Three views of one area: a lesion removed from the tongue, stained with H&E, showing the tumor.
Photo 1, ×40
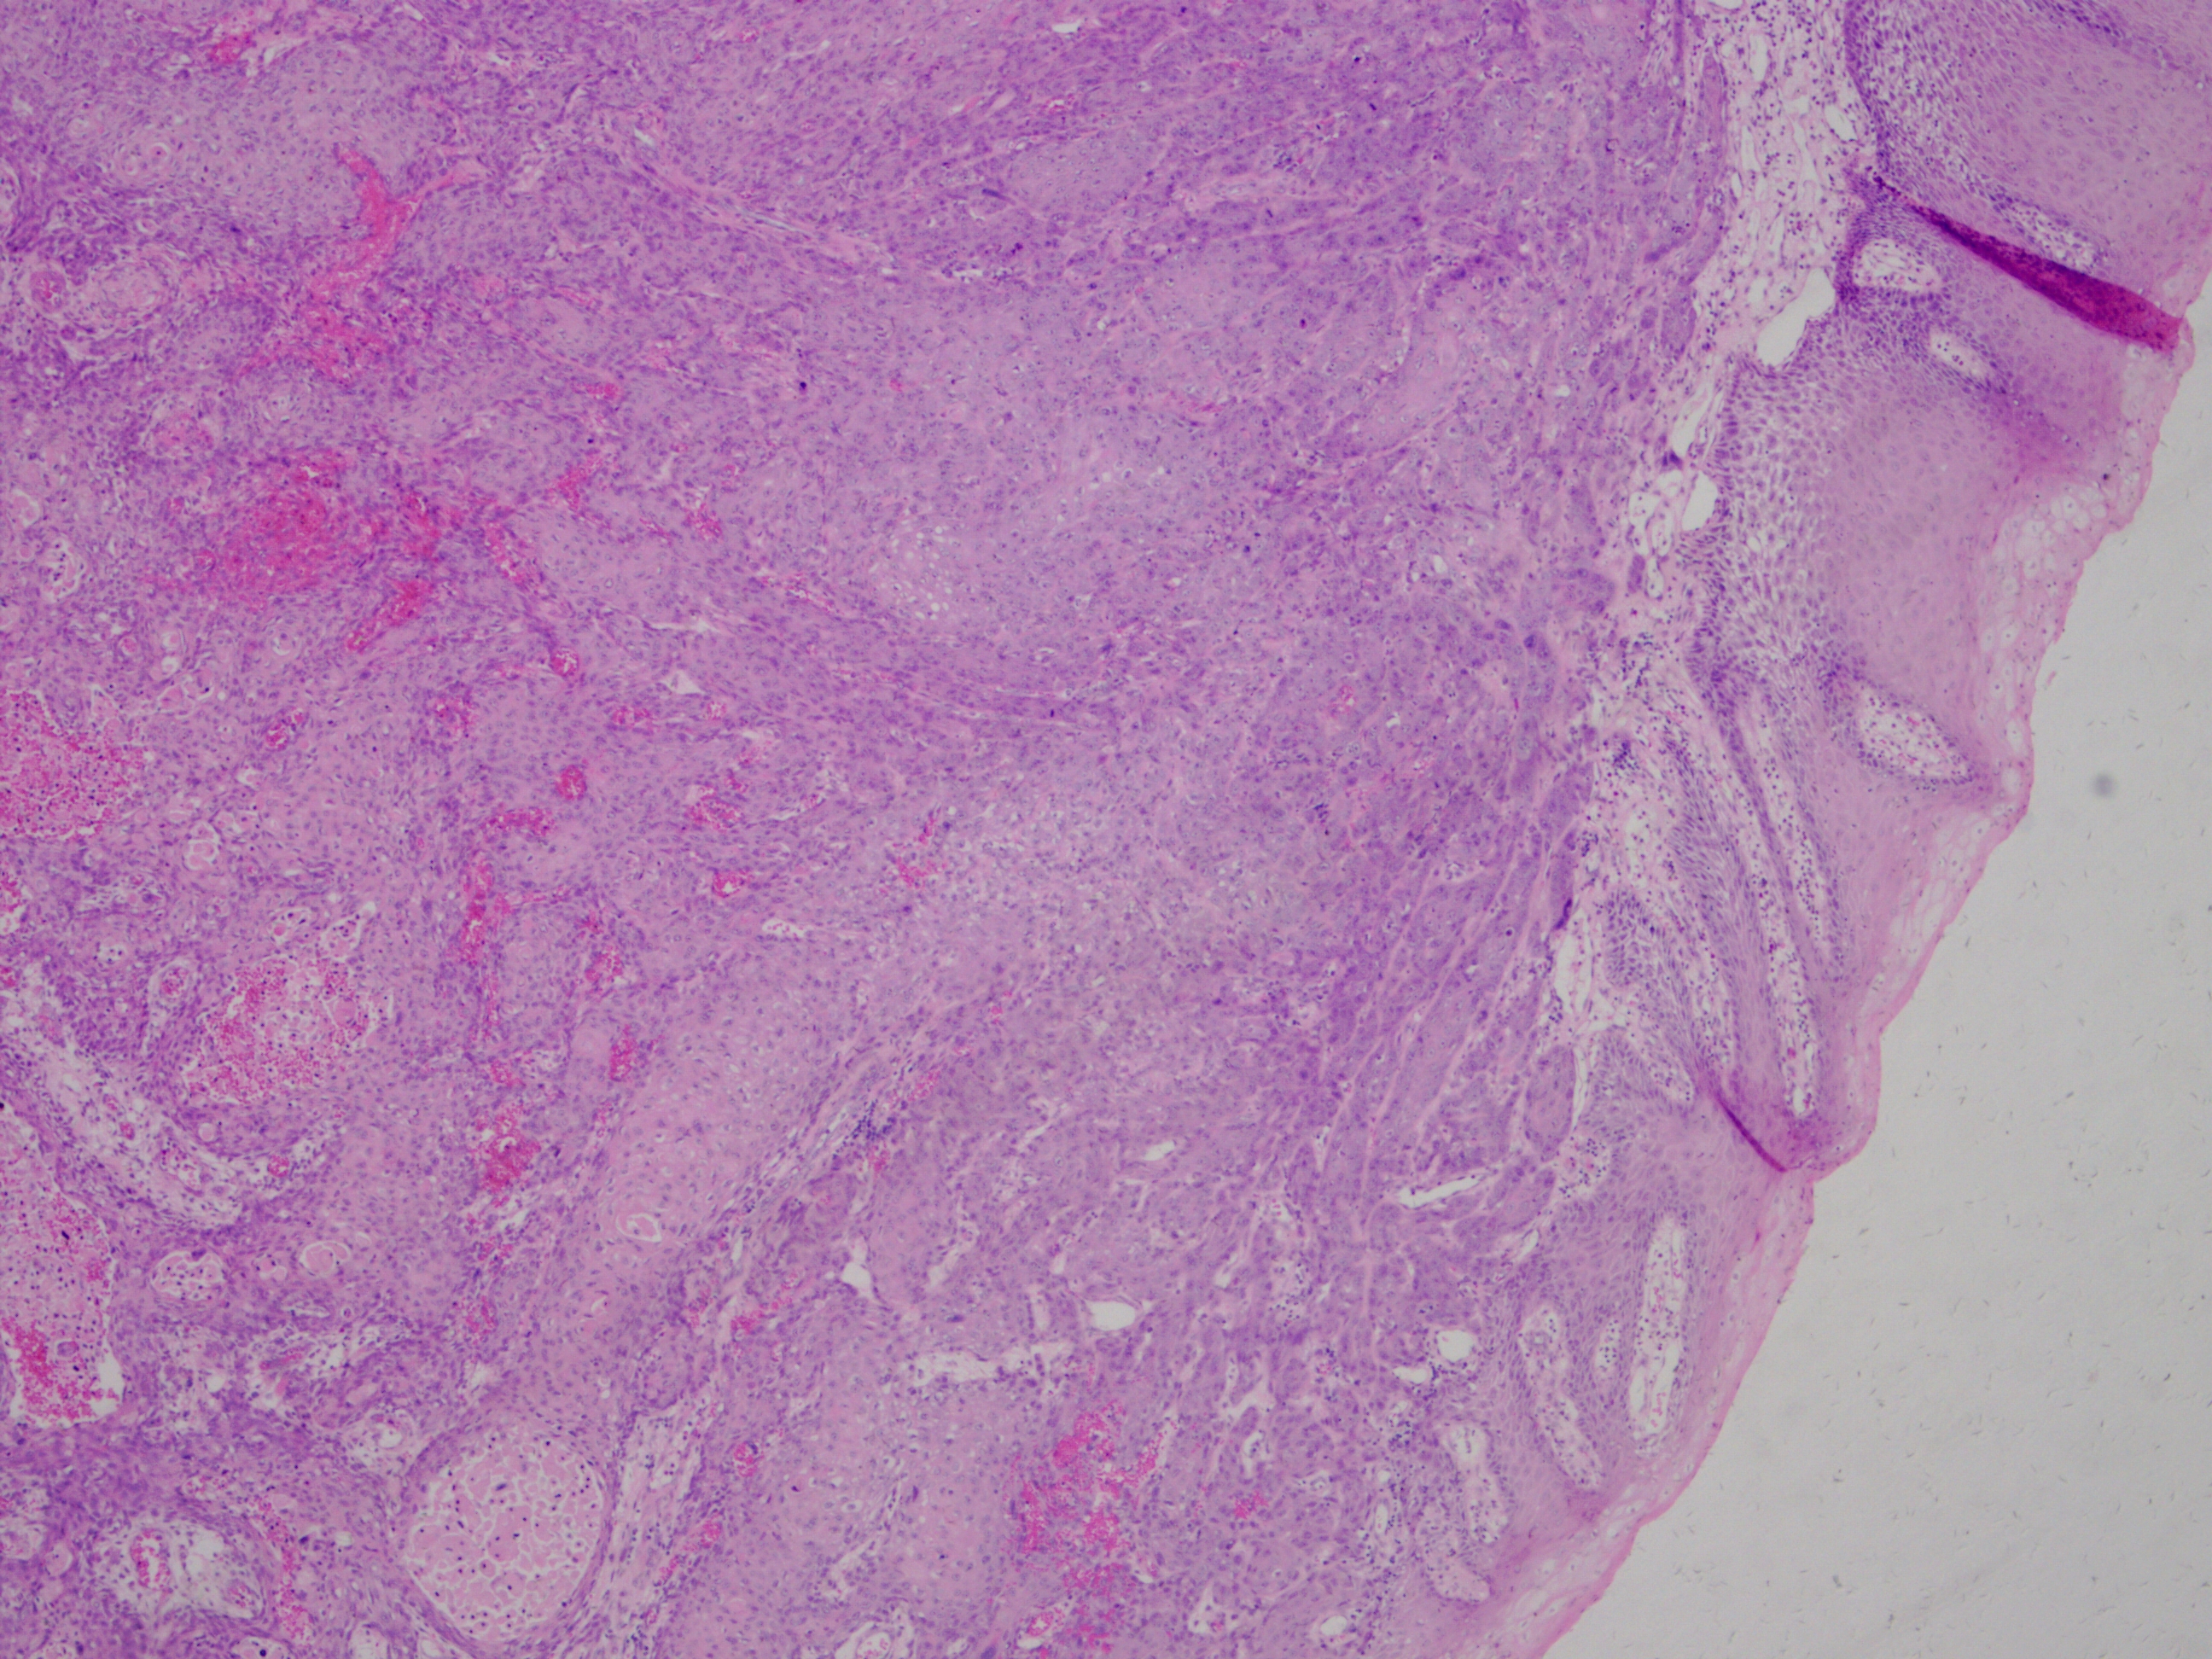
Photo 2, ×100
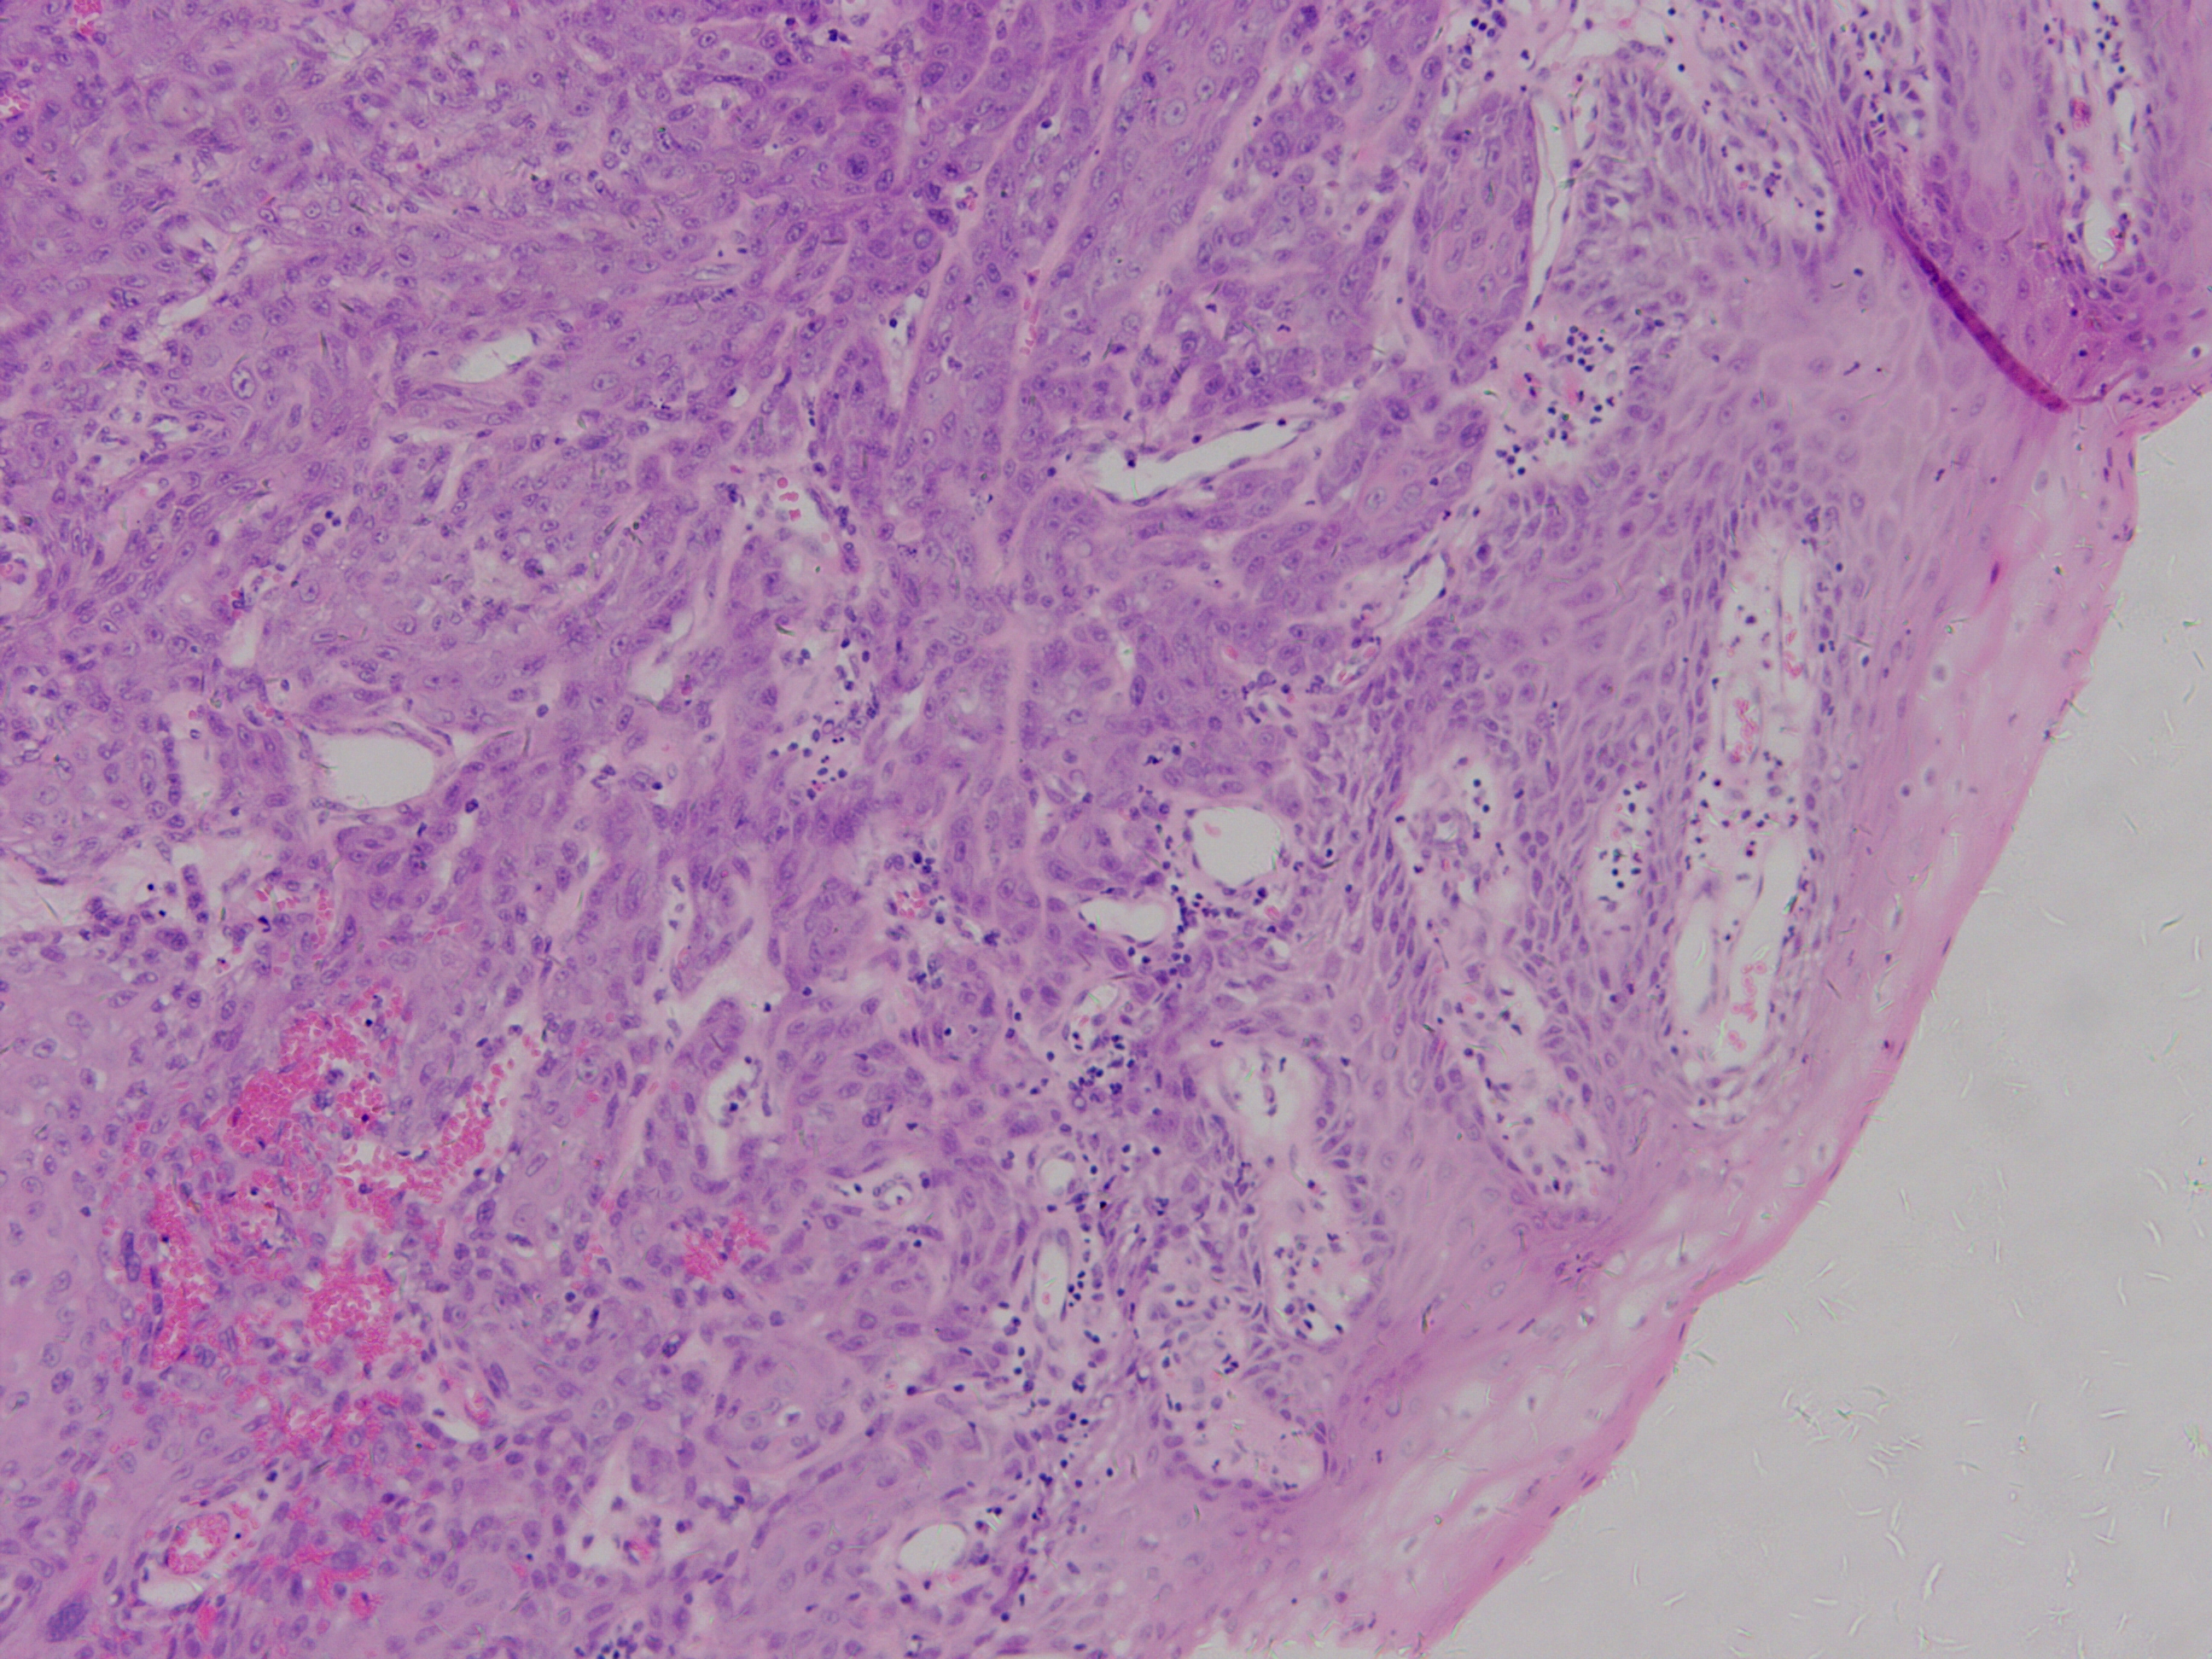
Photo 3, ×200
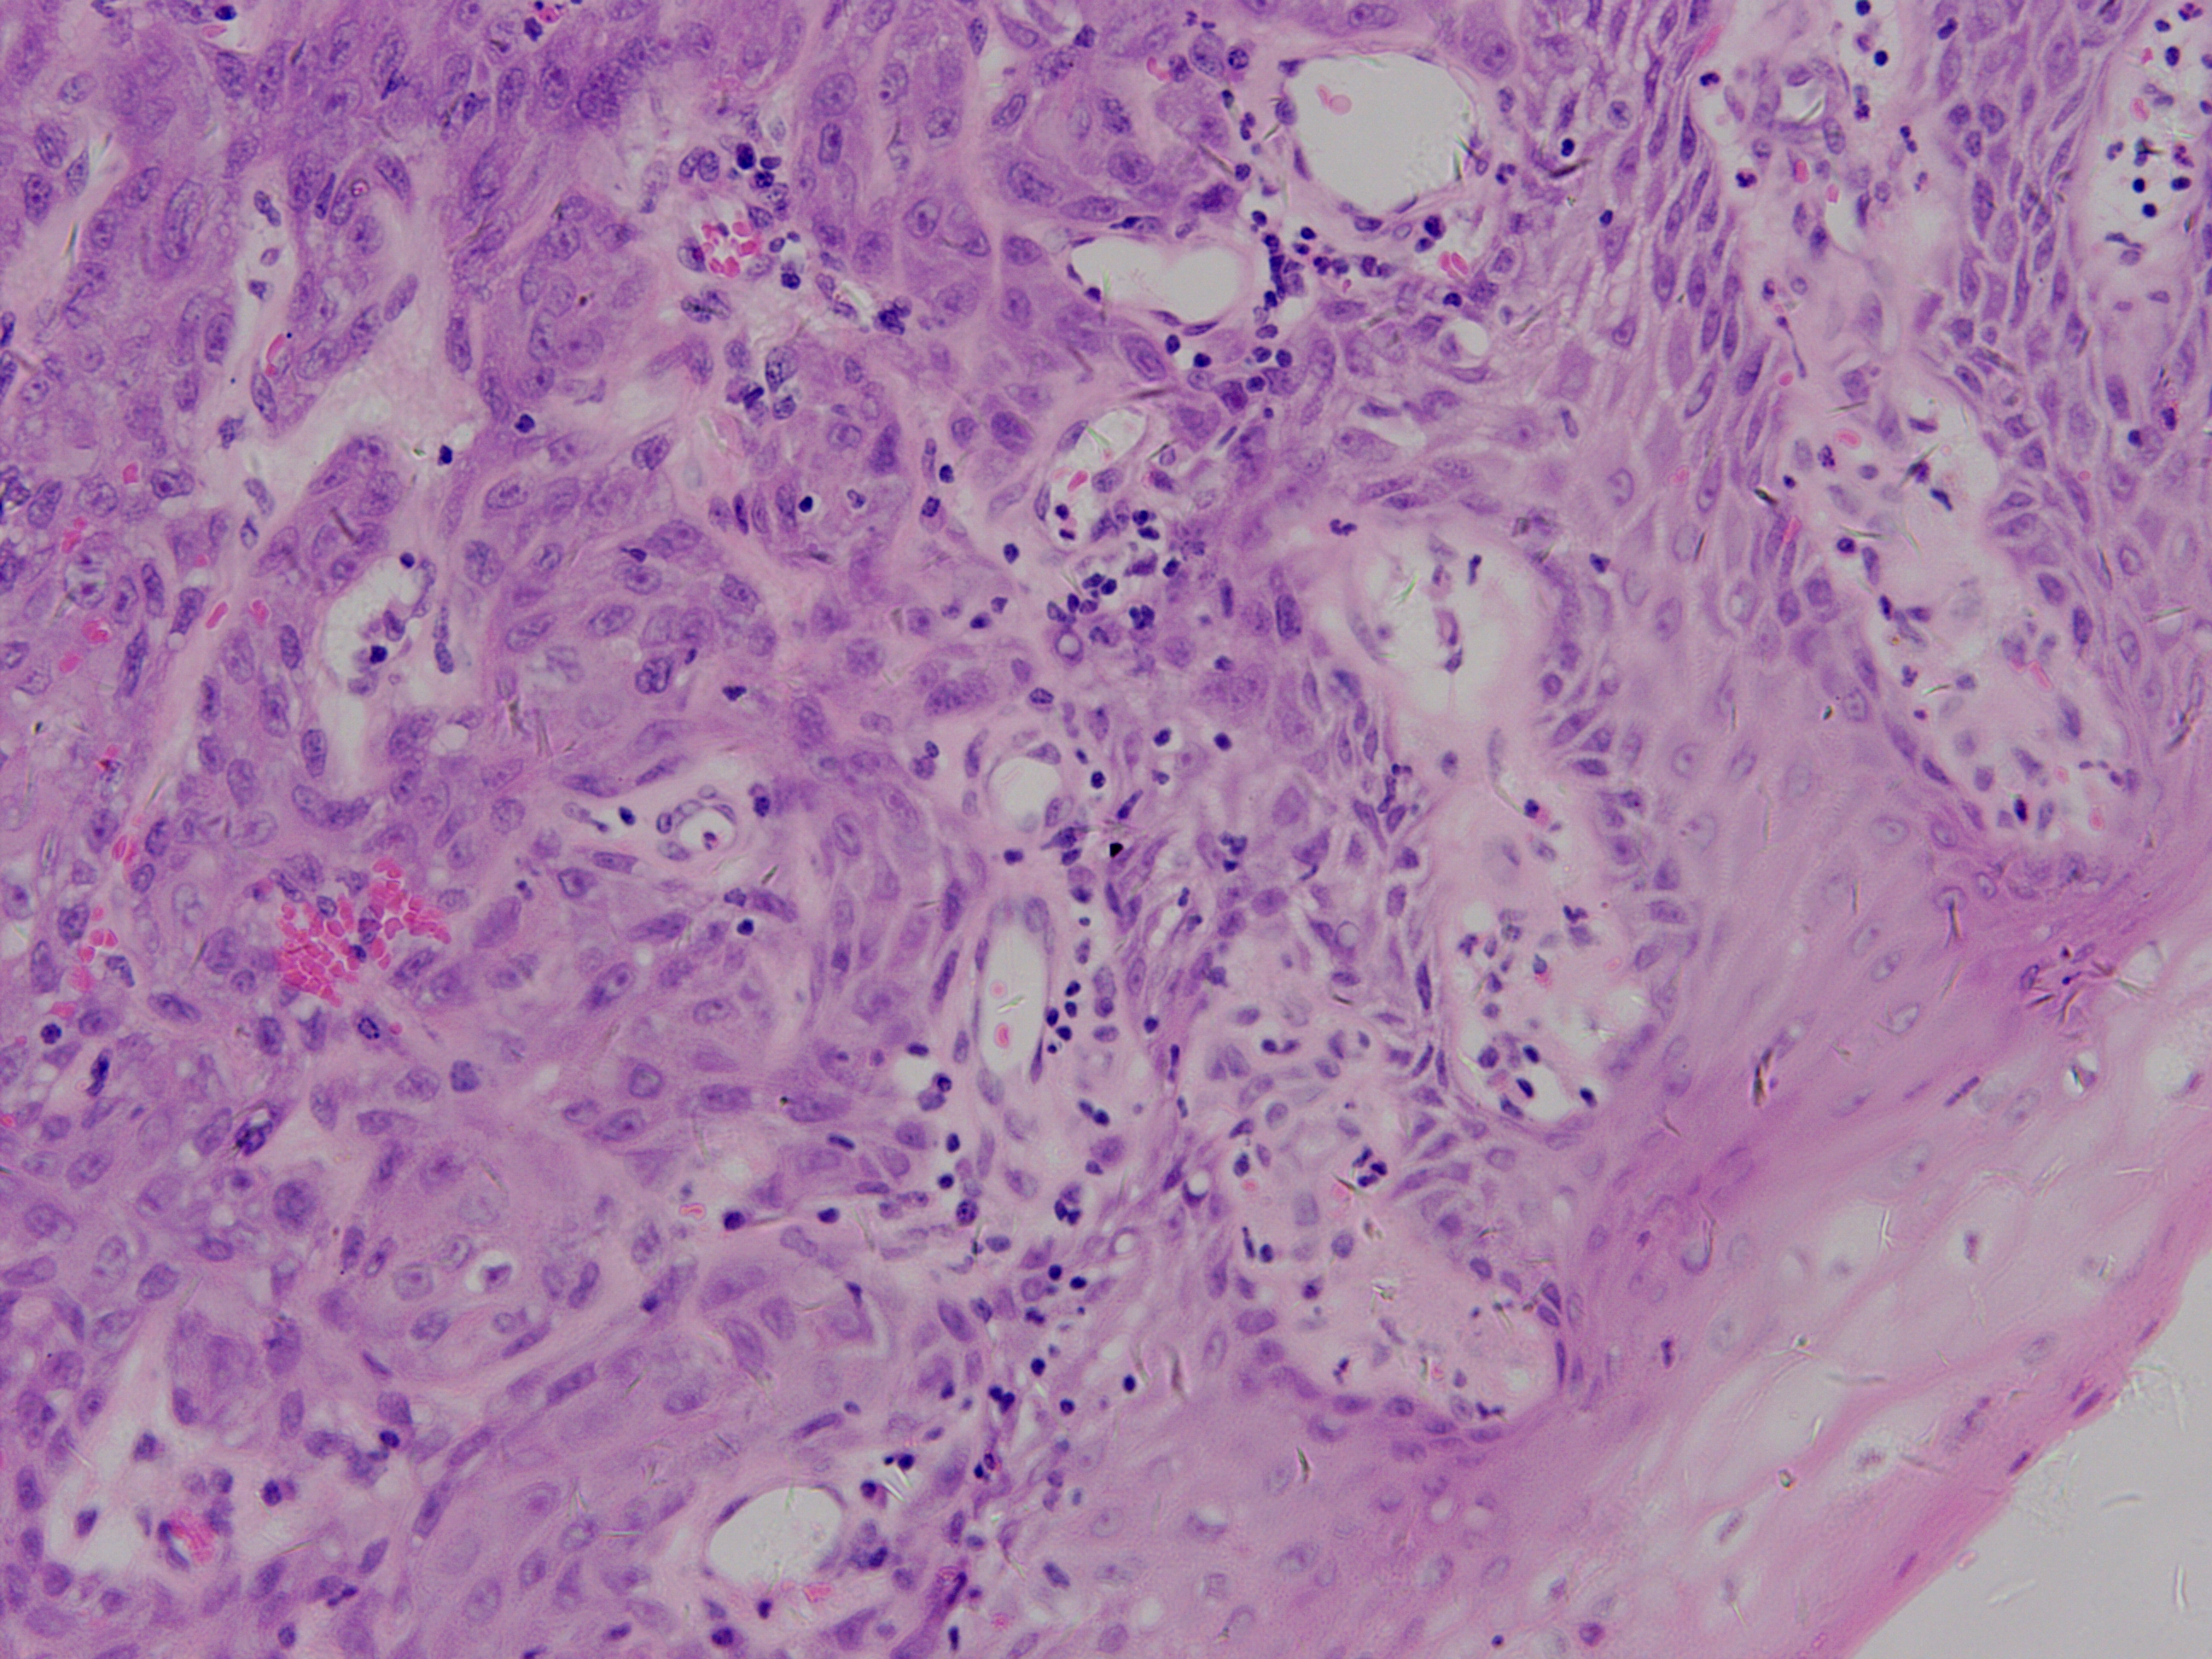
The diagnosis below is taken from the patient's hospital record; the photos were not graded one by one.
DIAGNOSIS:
Moderately differentiated oral squamous cell carcinoma.